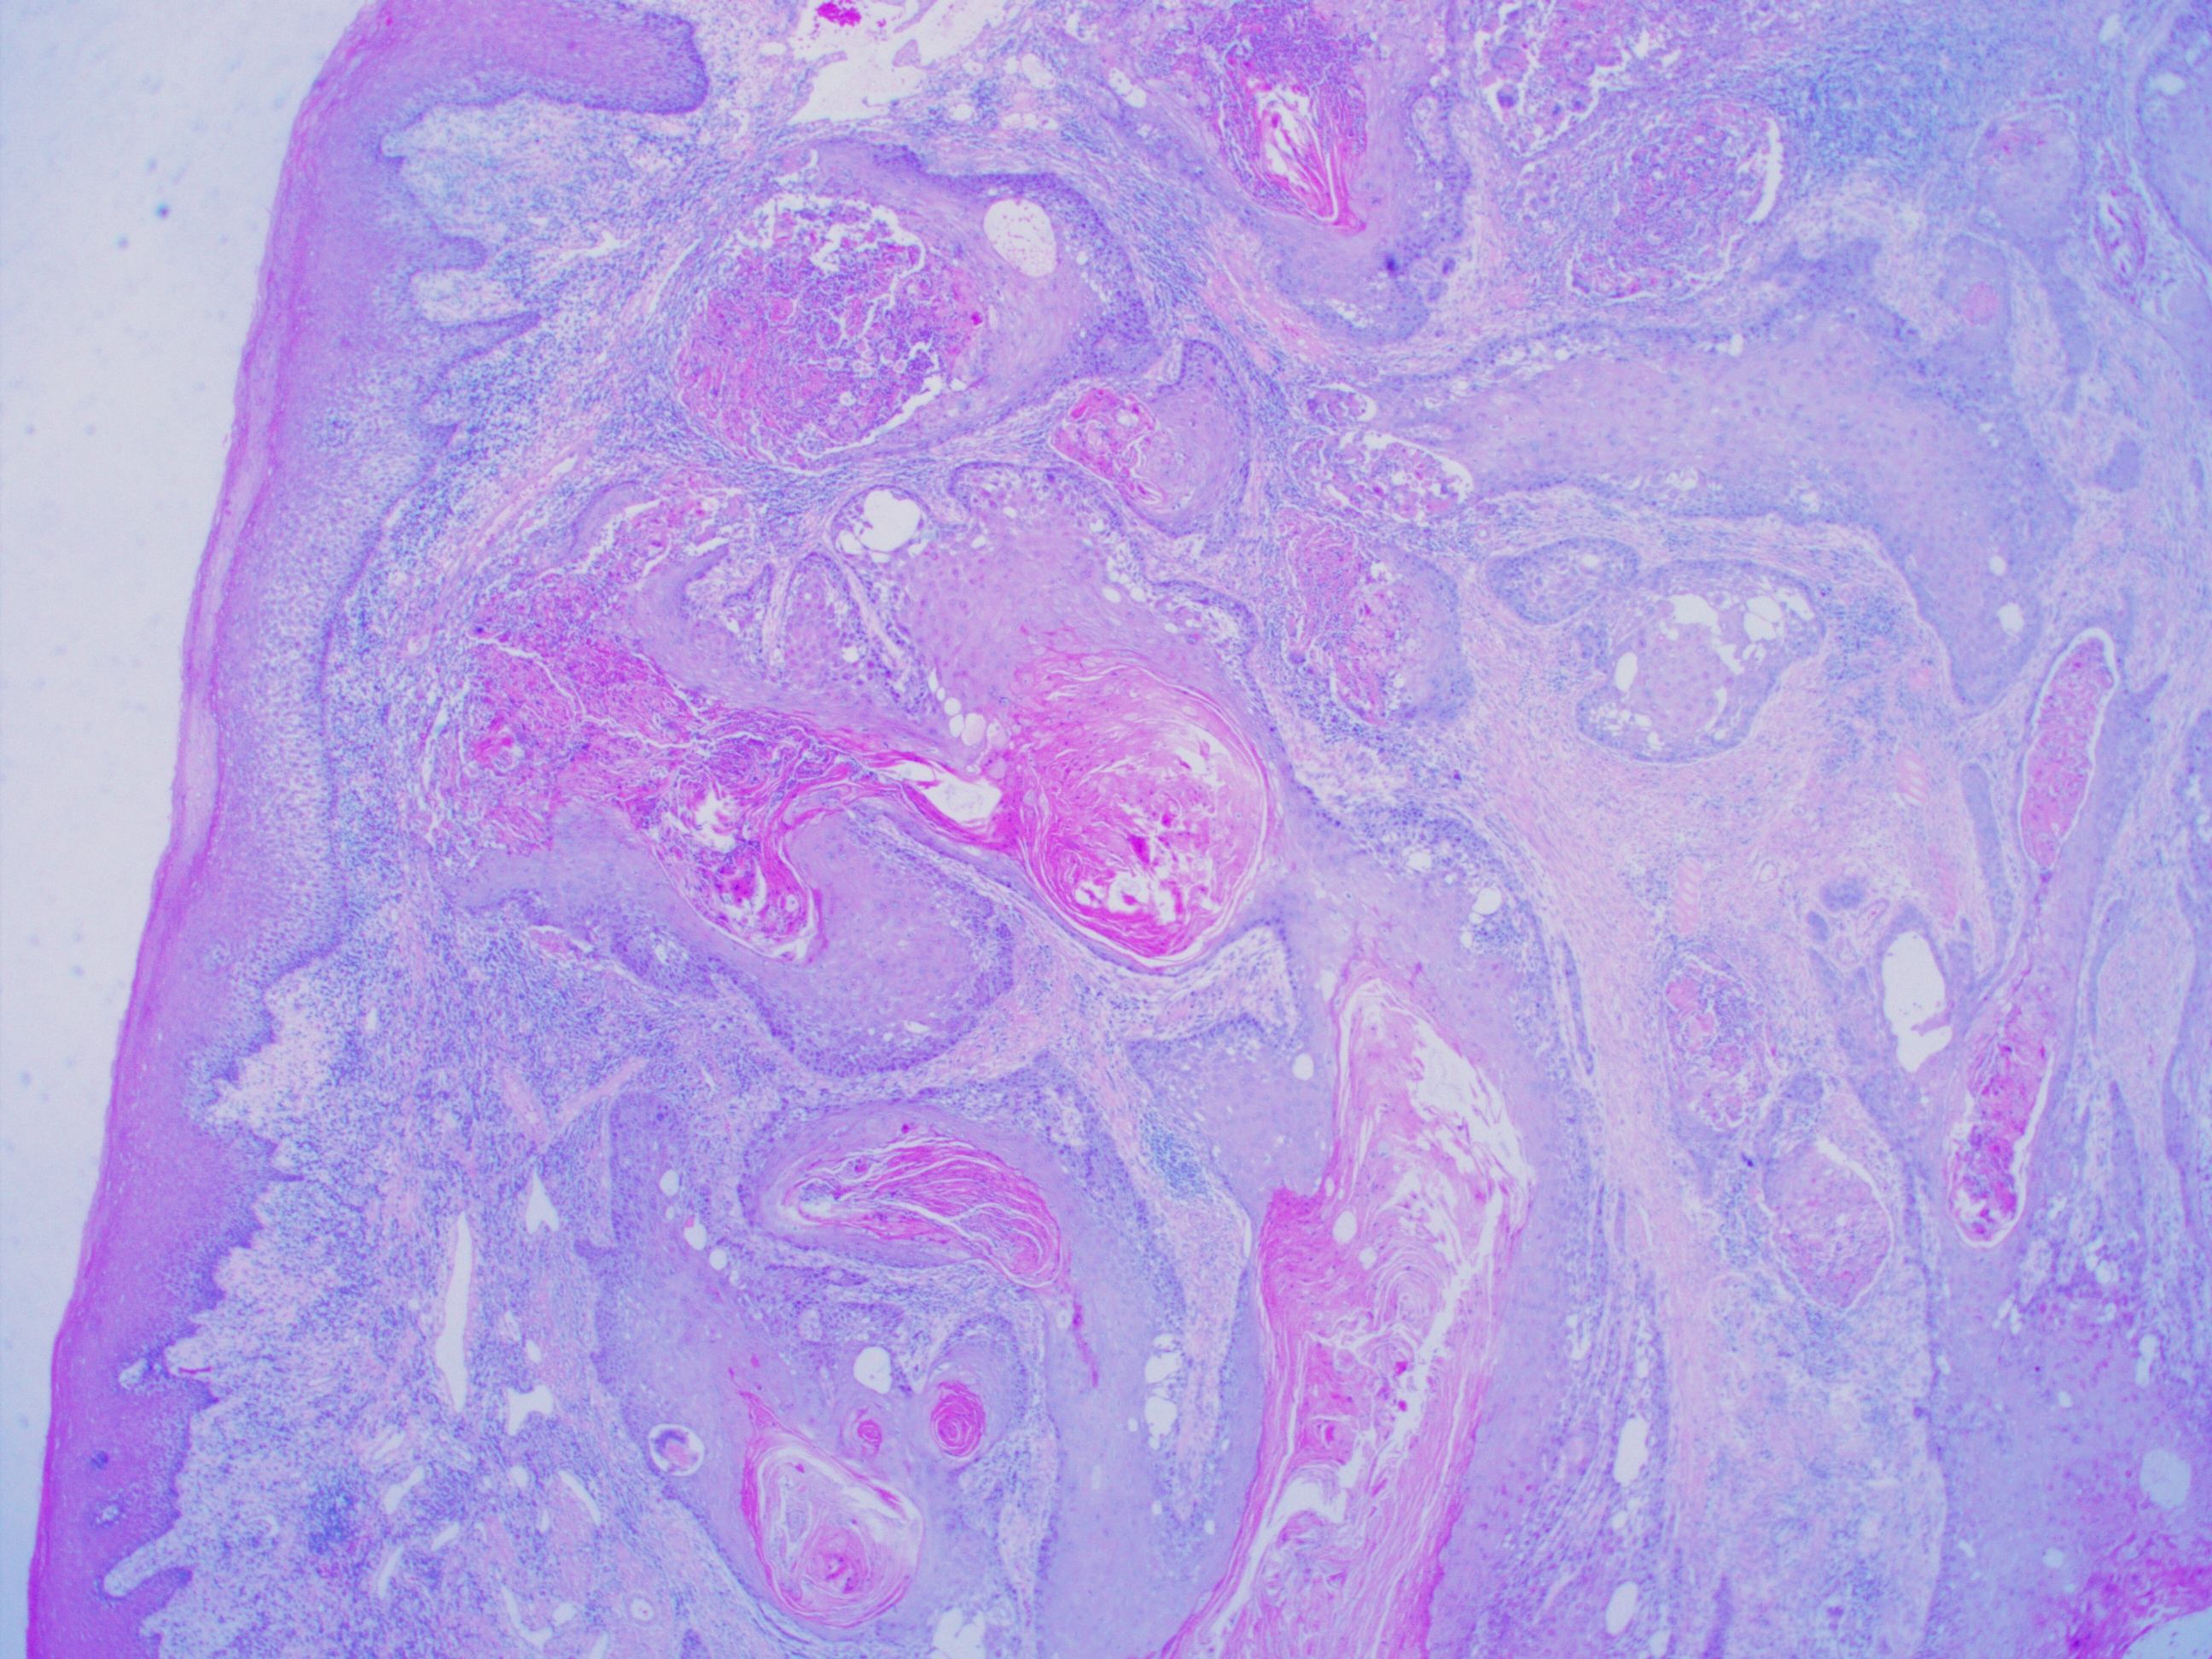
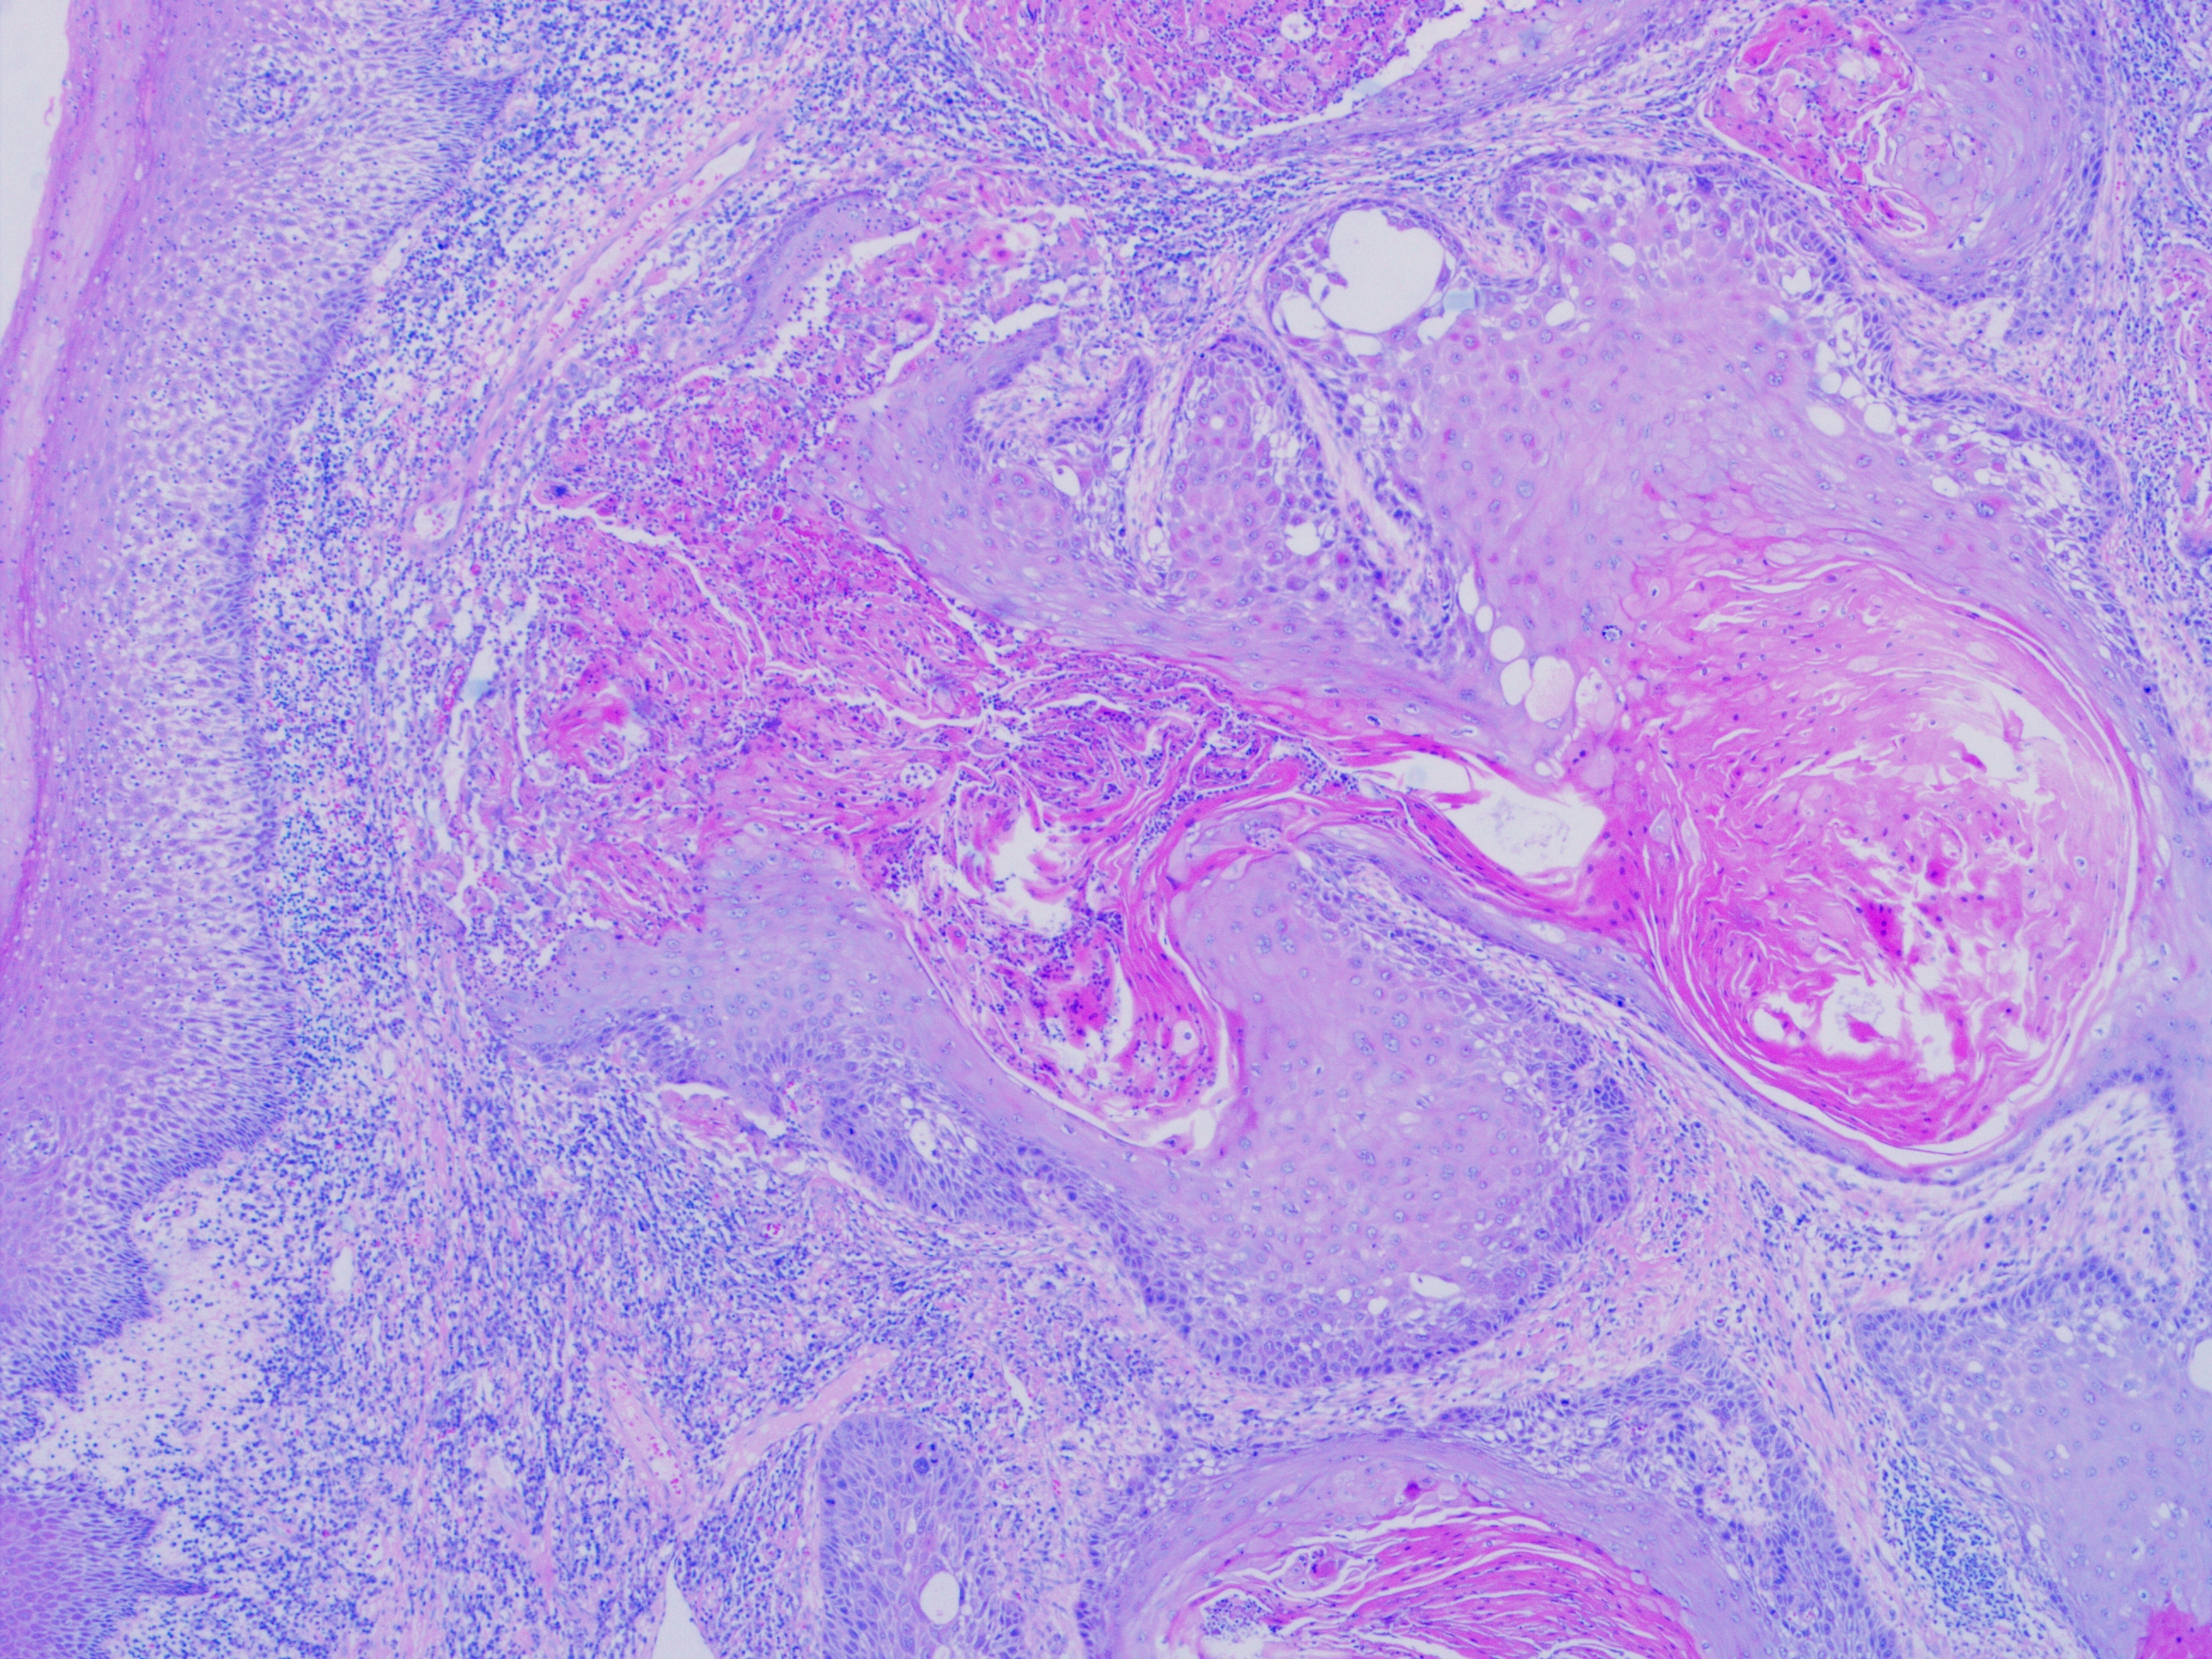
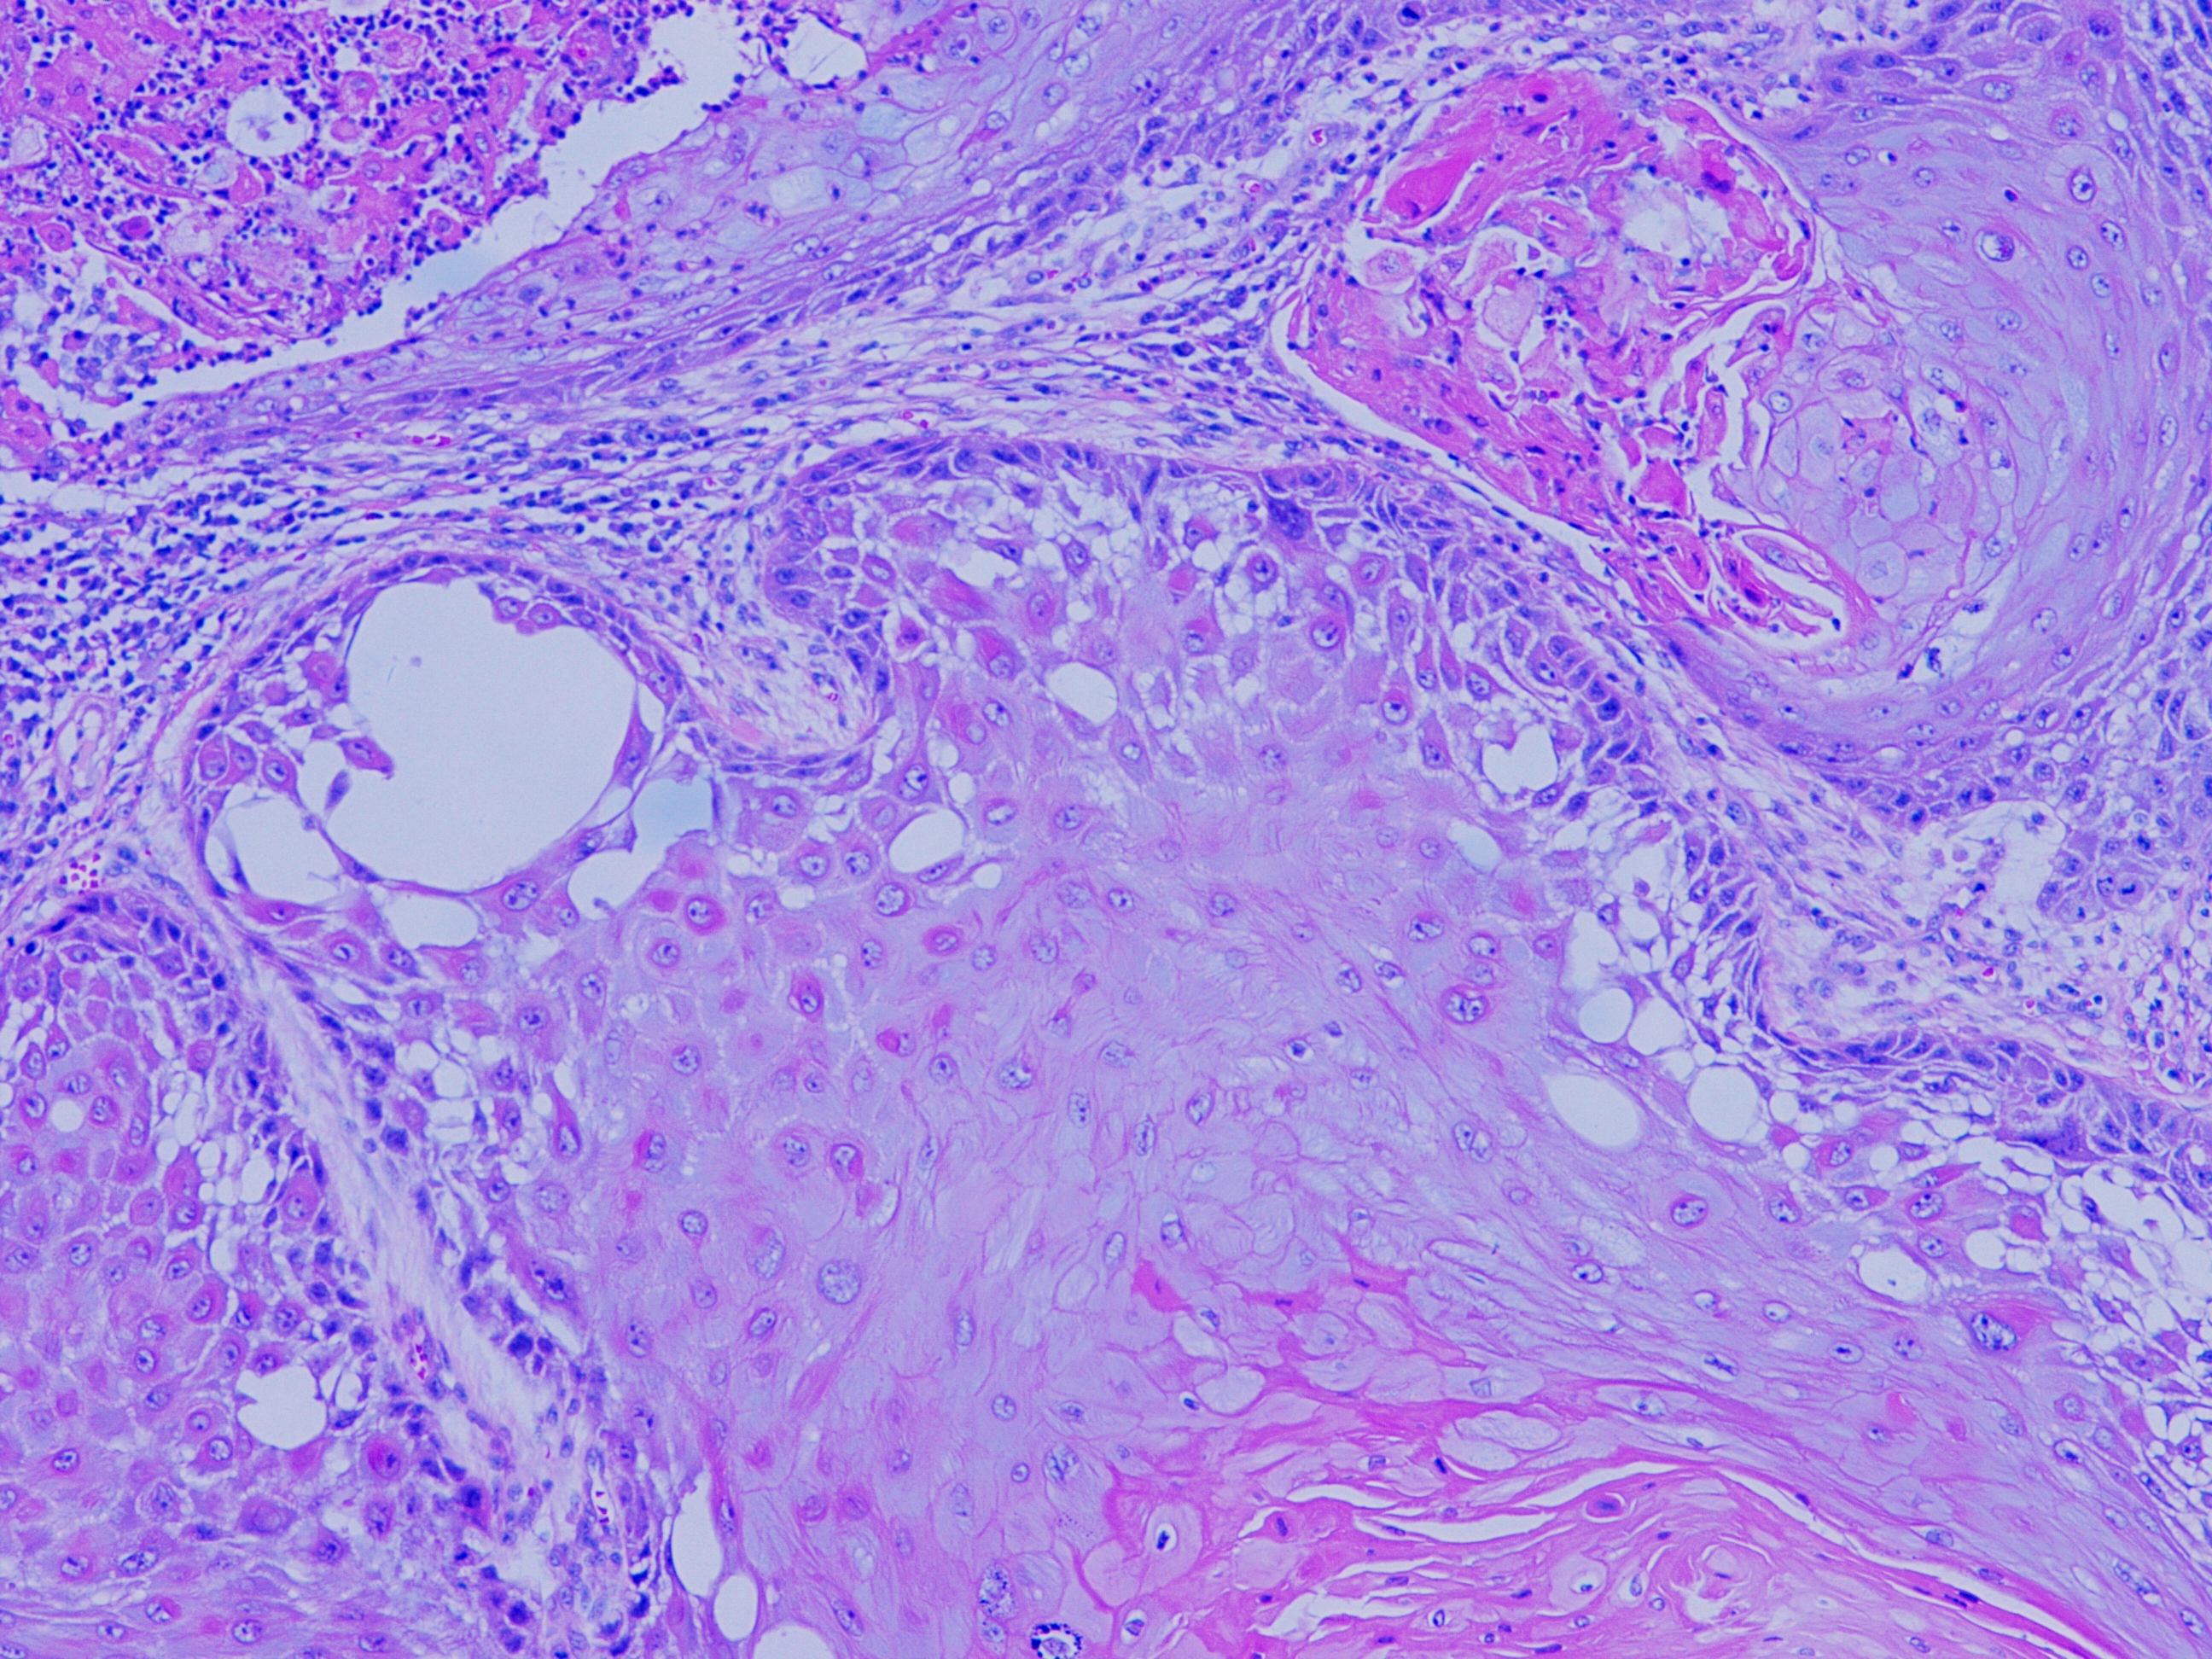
Formalin-fixed, paraffin-embedded tissue from the tongue, stained with H&E; three microscope photos from the tumor at ×20, ×40 and ×100, in that order.
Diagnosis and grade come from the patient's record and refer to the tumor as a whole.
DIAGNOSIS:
Squamous cell carcinoma (SCC), well differentiated.